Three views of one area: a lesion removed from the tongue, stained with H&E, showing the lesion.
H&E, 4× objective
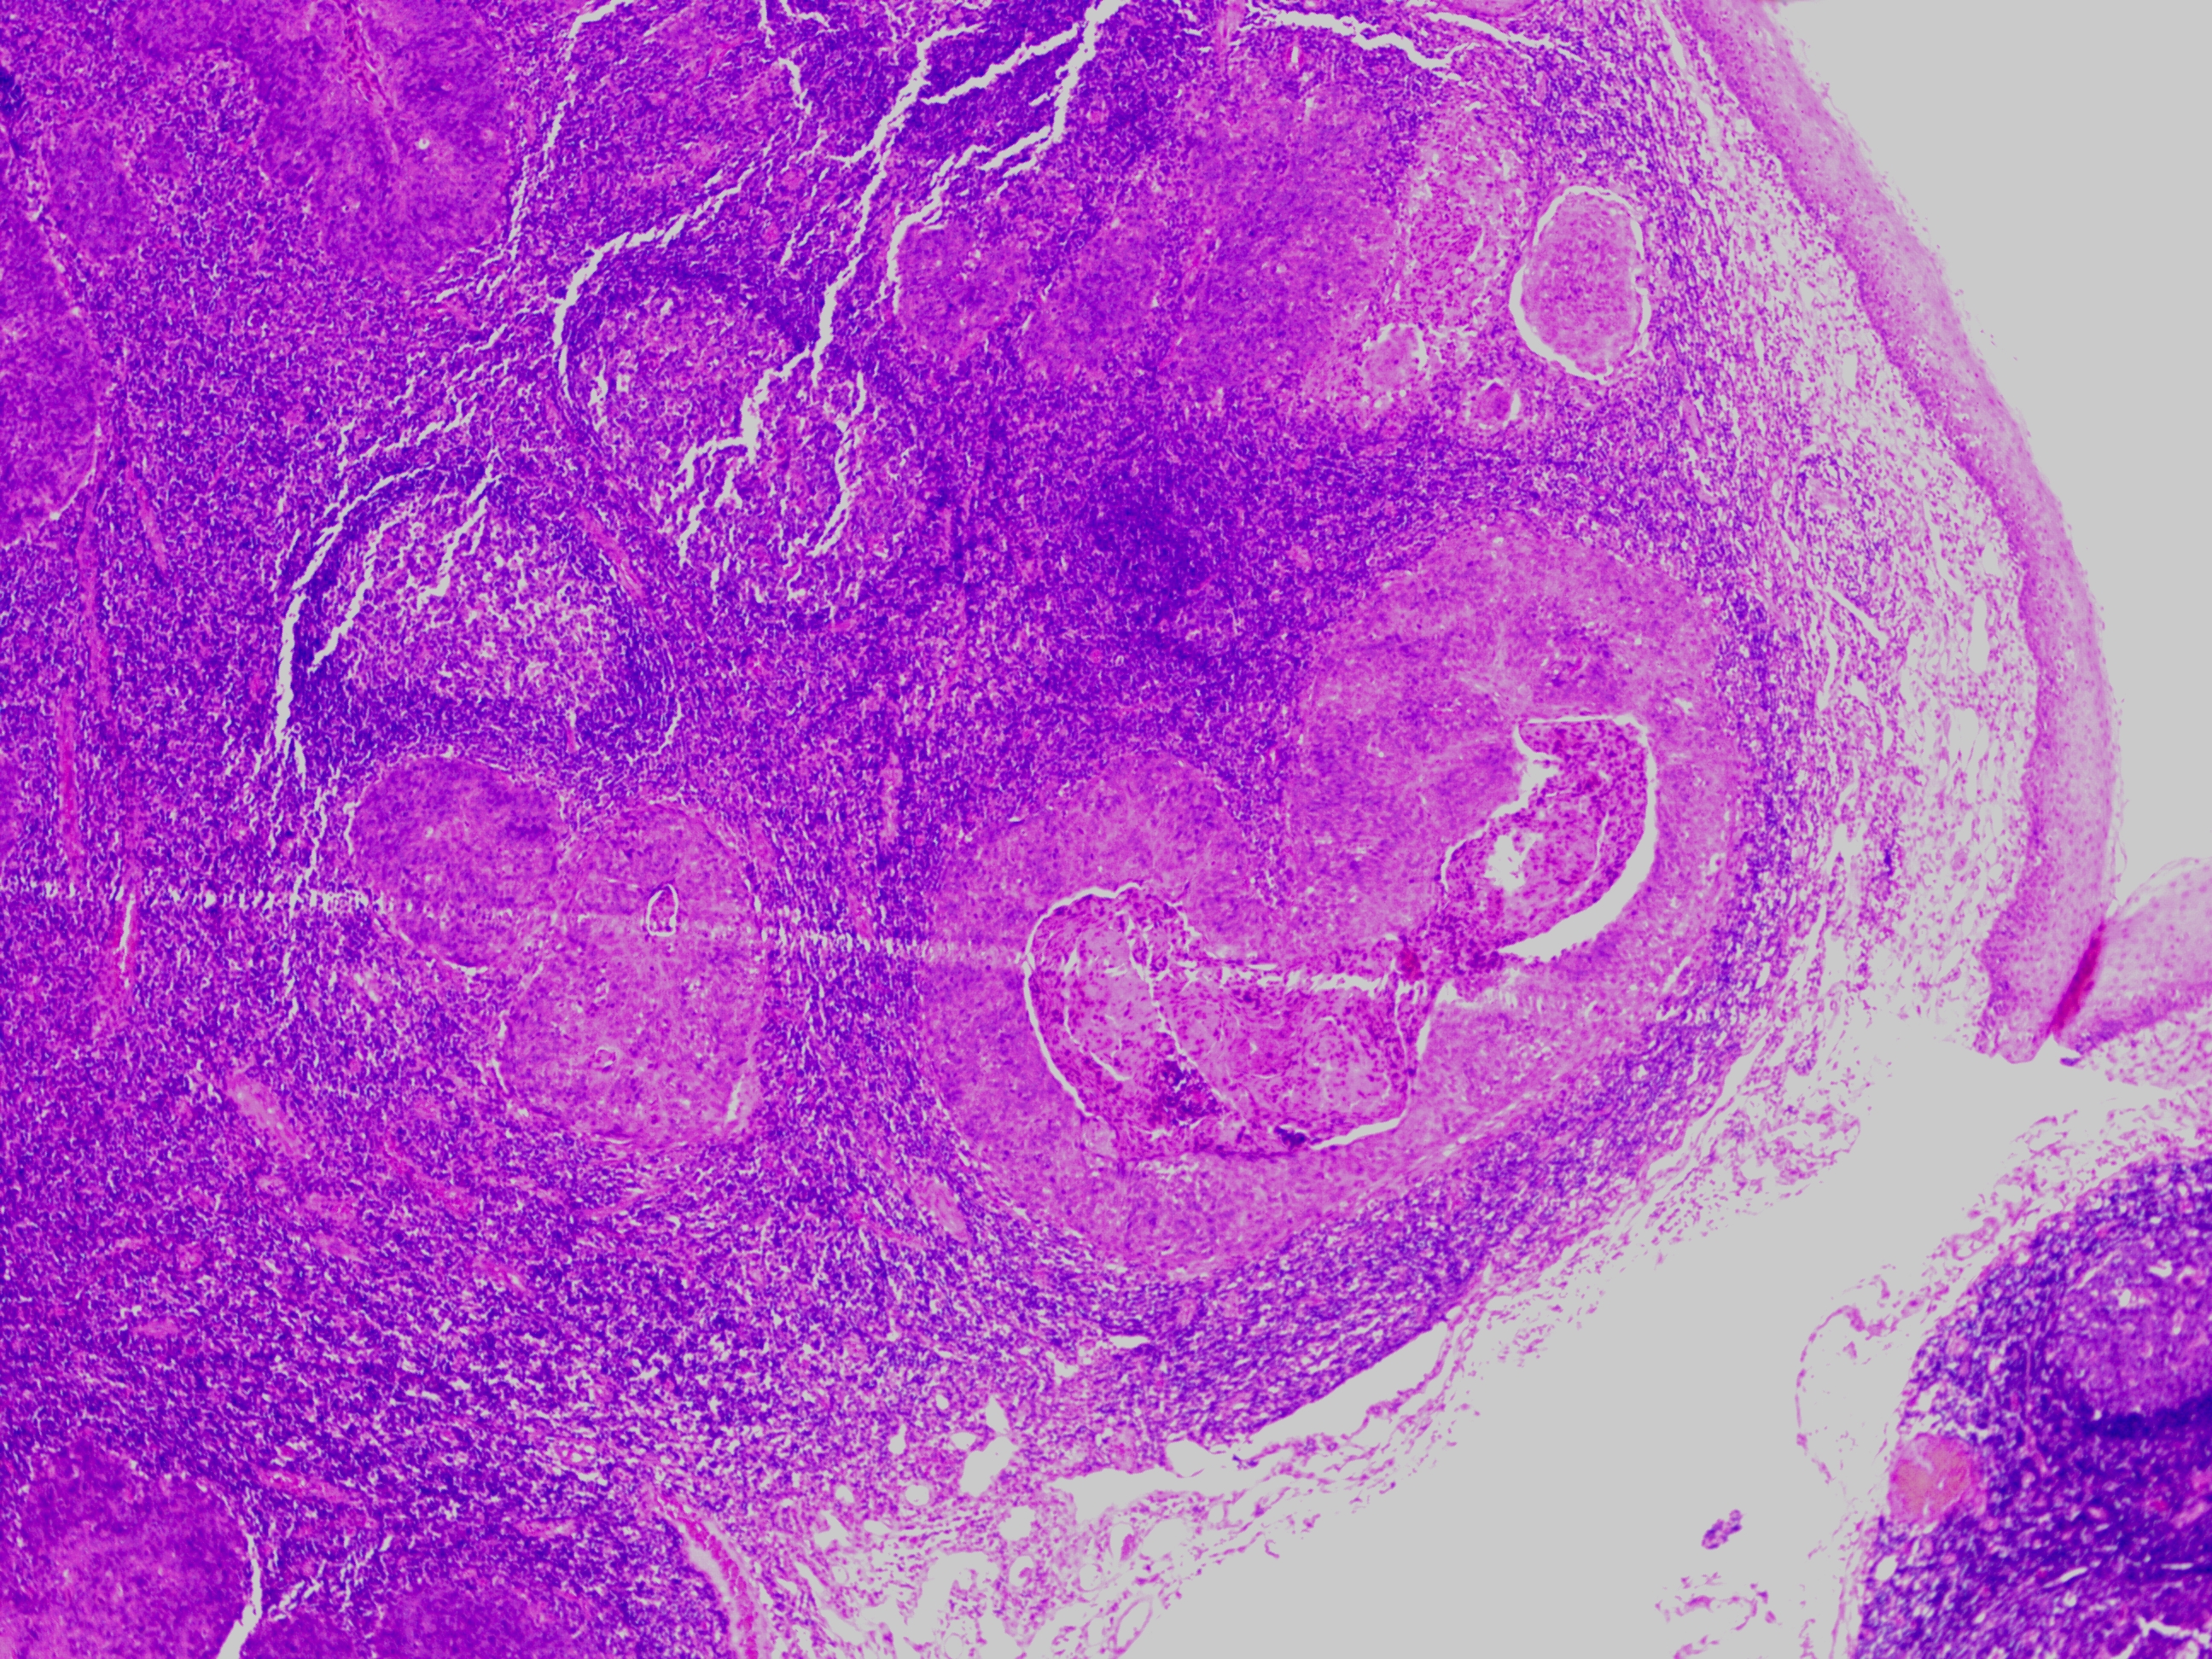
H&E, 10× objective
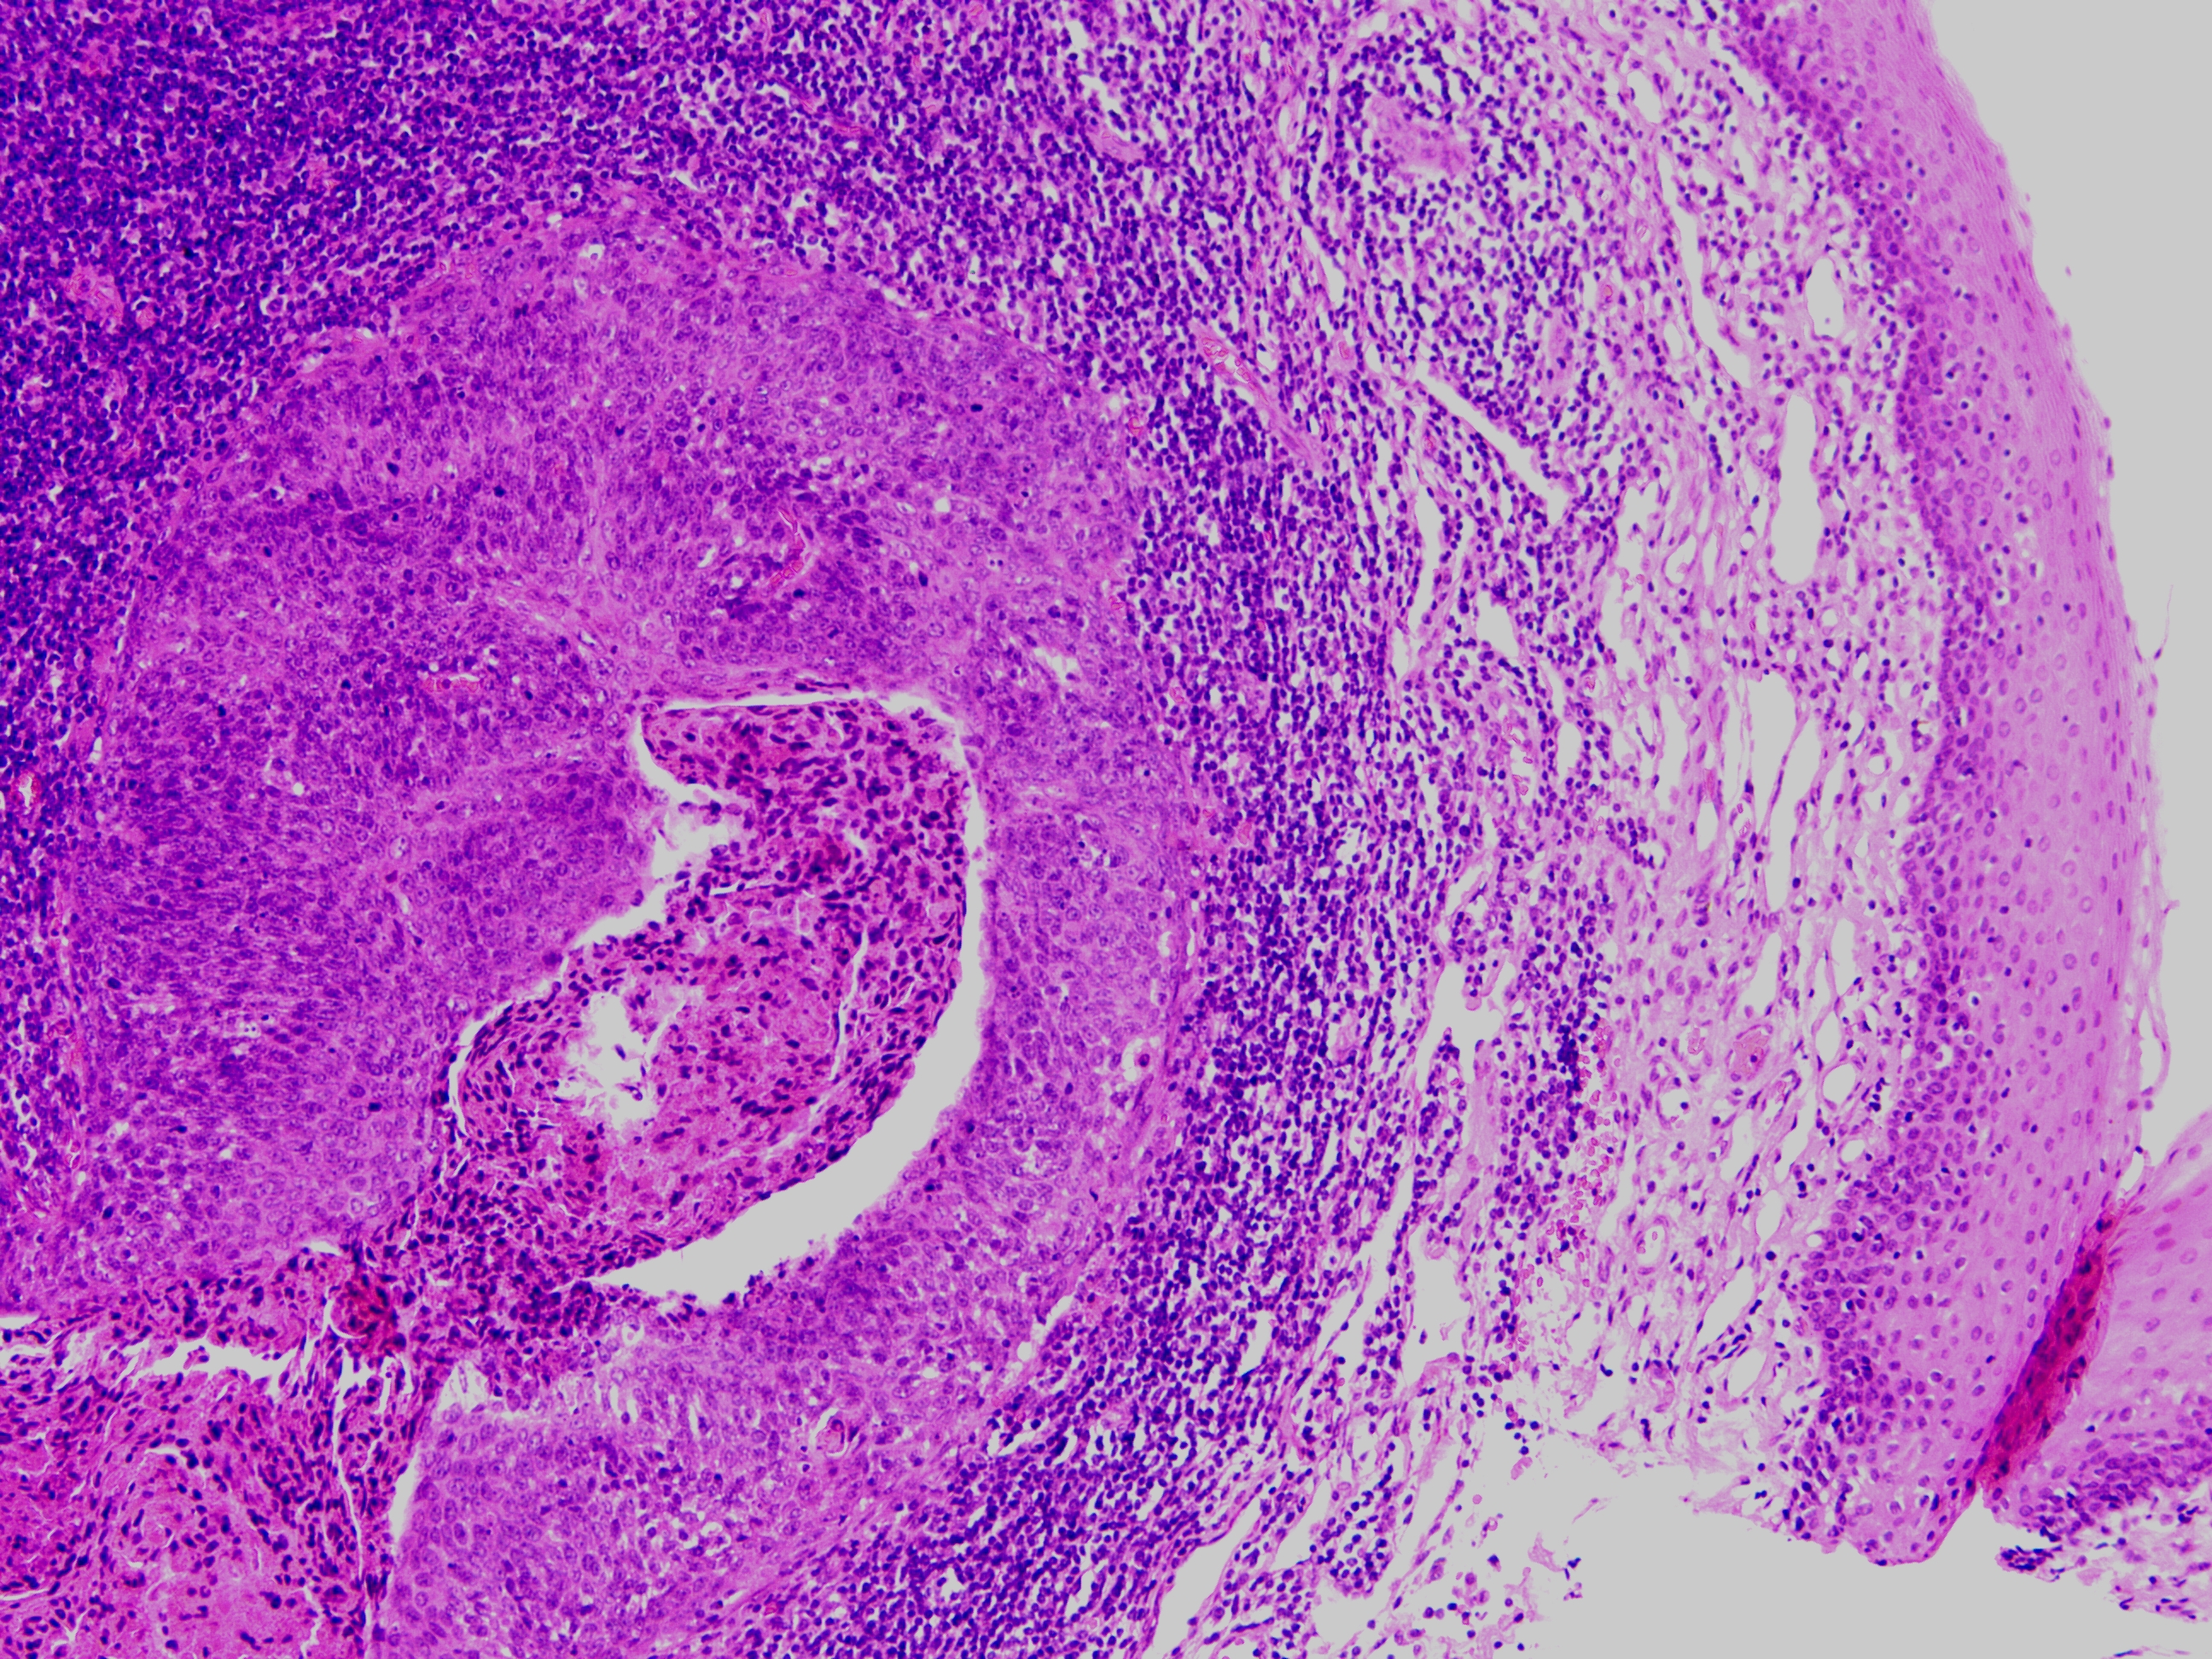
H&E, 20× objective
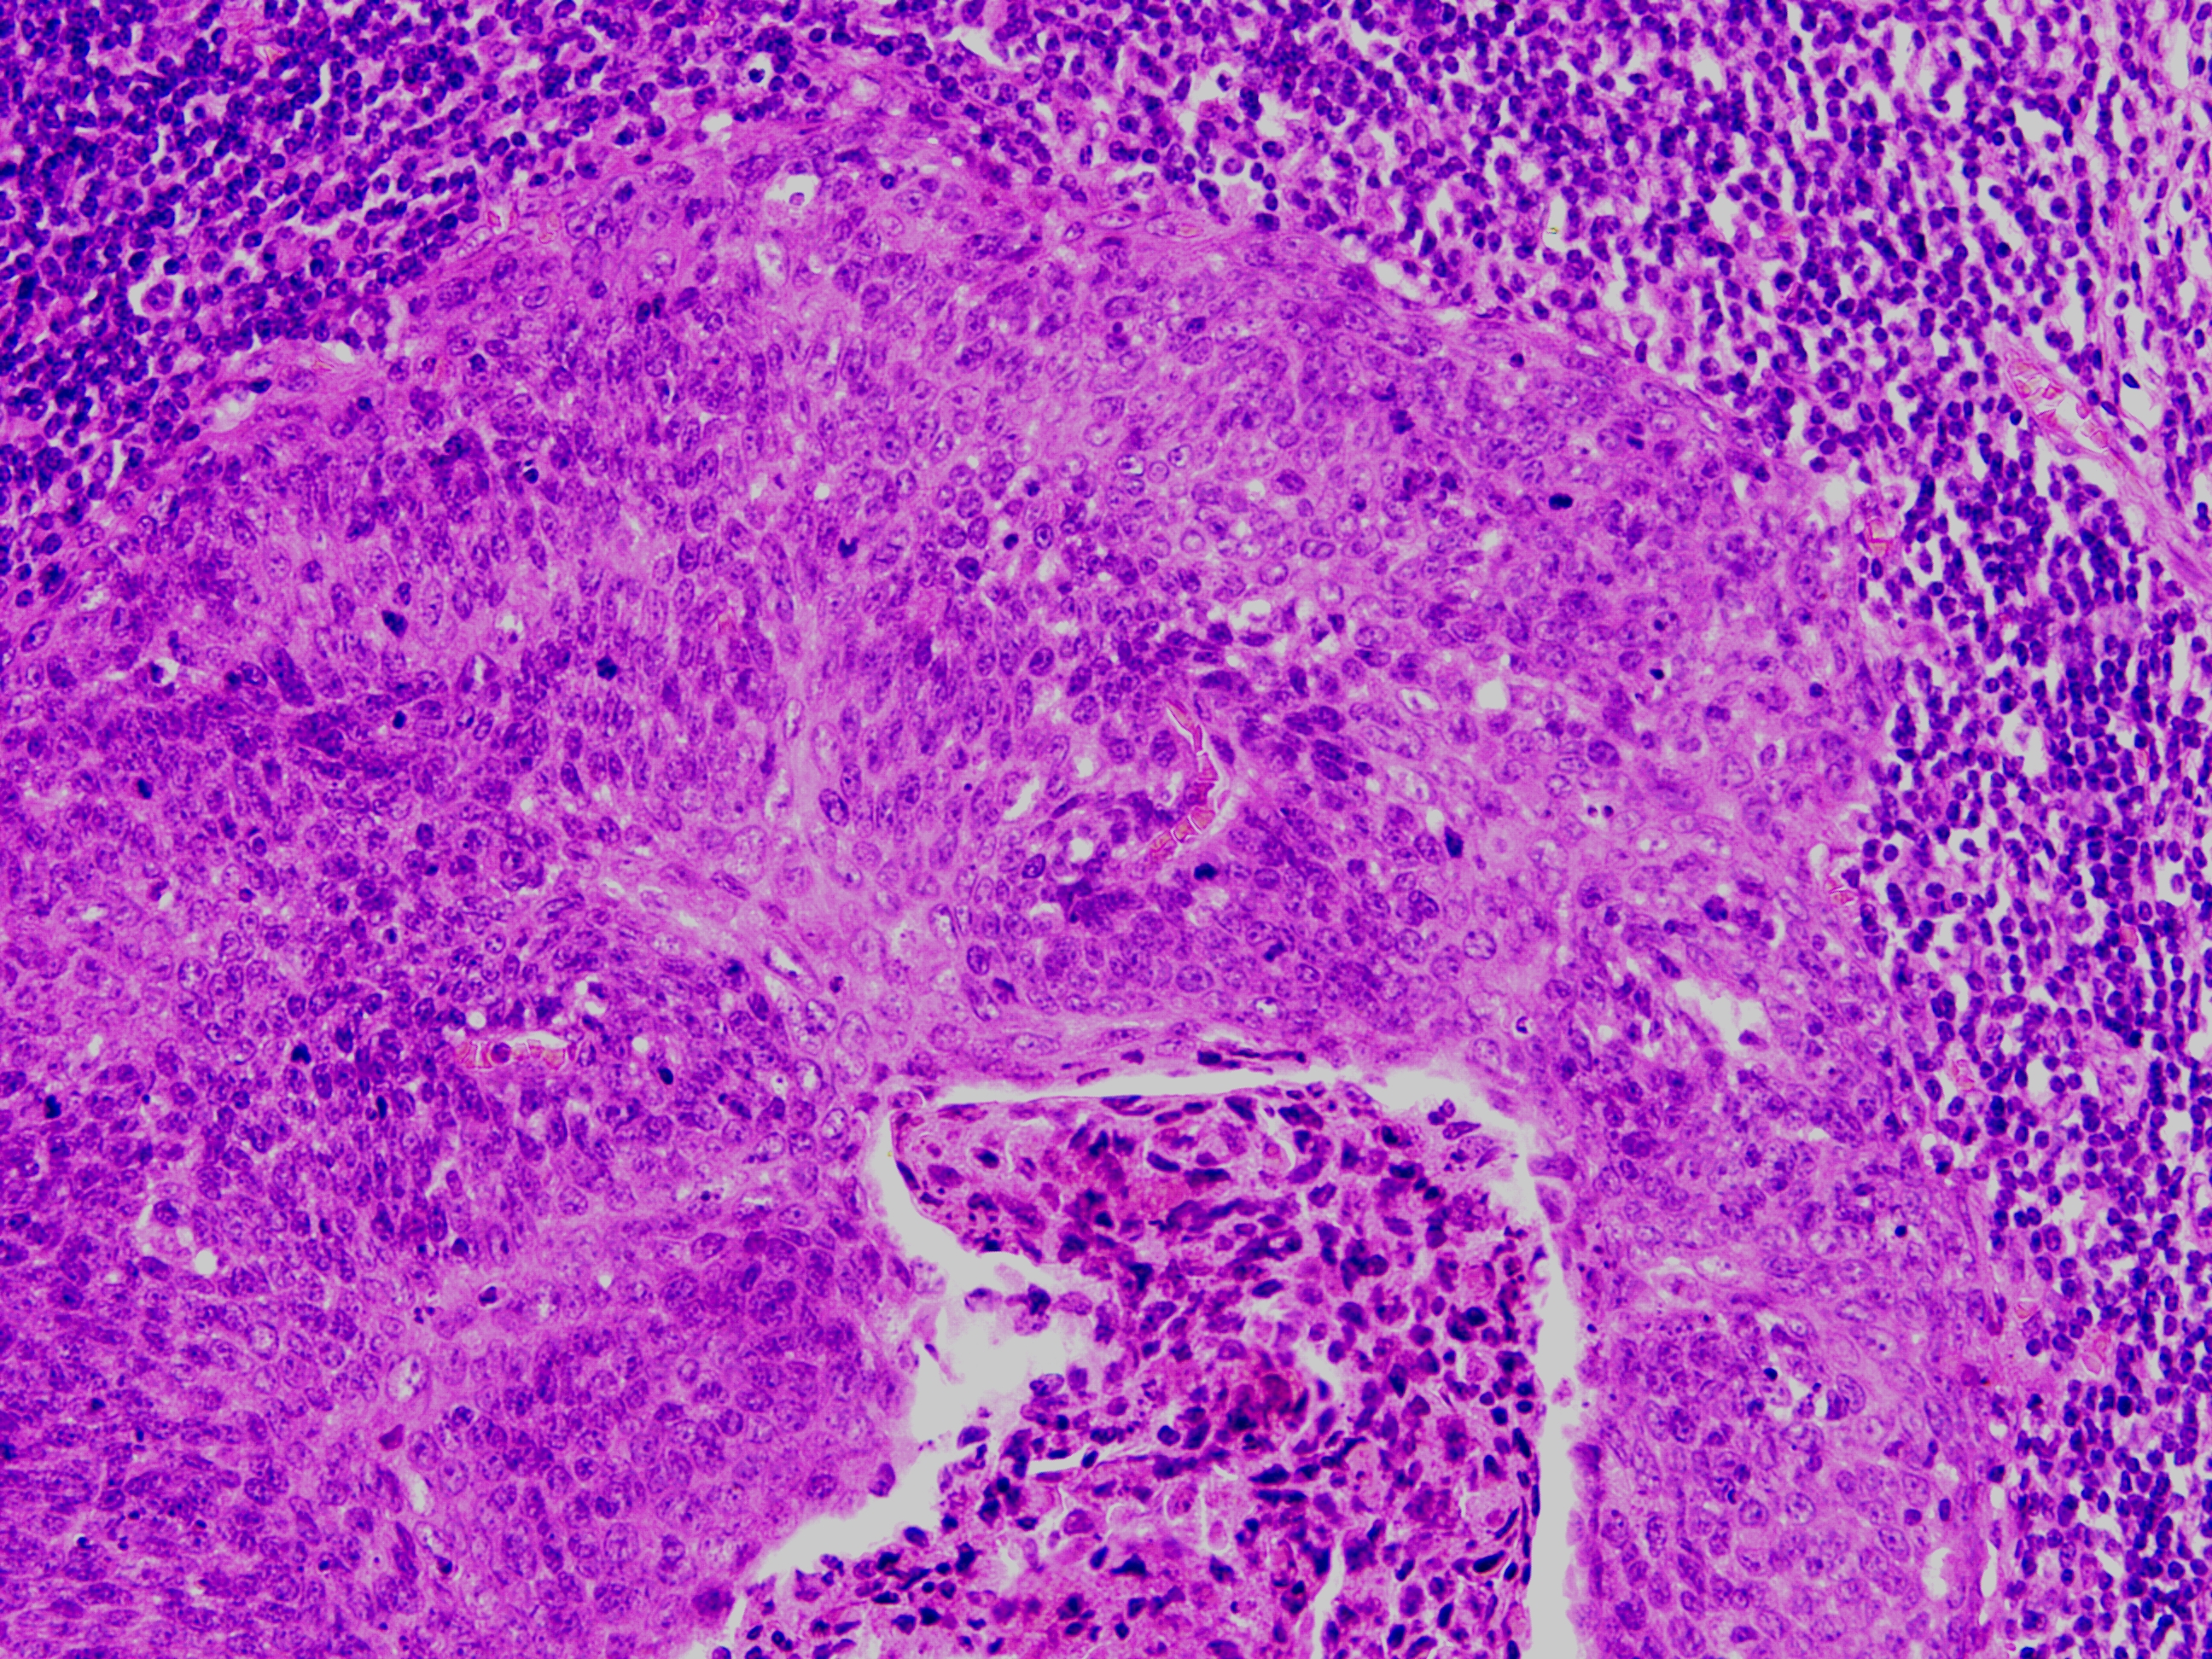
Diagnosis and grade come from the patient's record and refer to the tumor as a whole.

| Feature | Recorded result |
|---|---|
| Diagnosis | oral squamous cell carcinoma |
| Tumor differentiation | poorly differentiated |